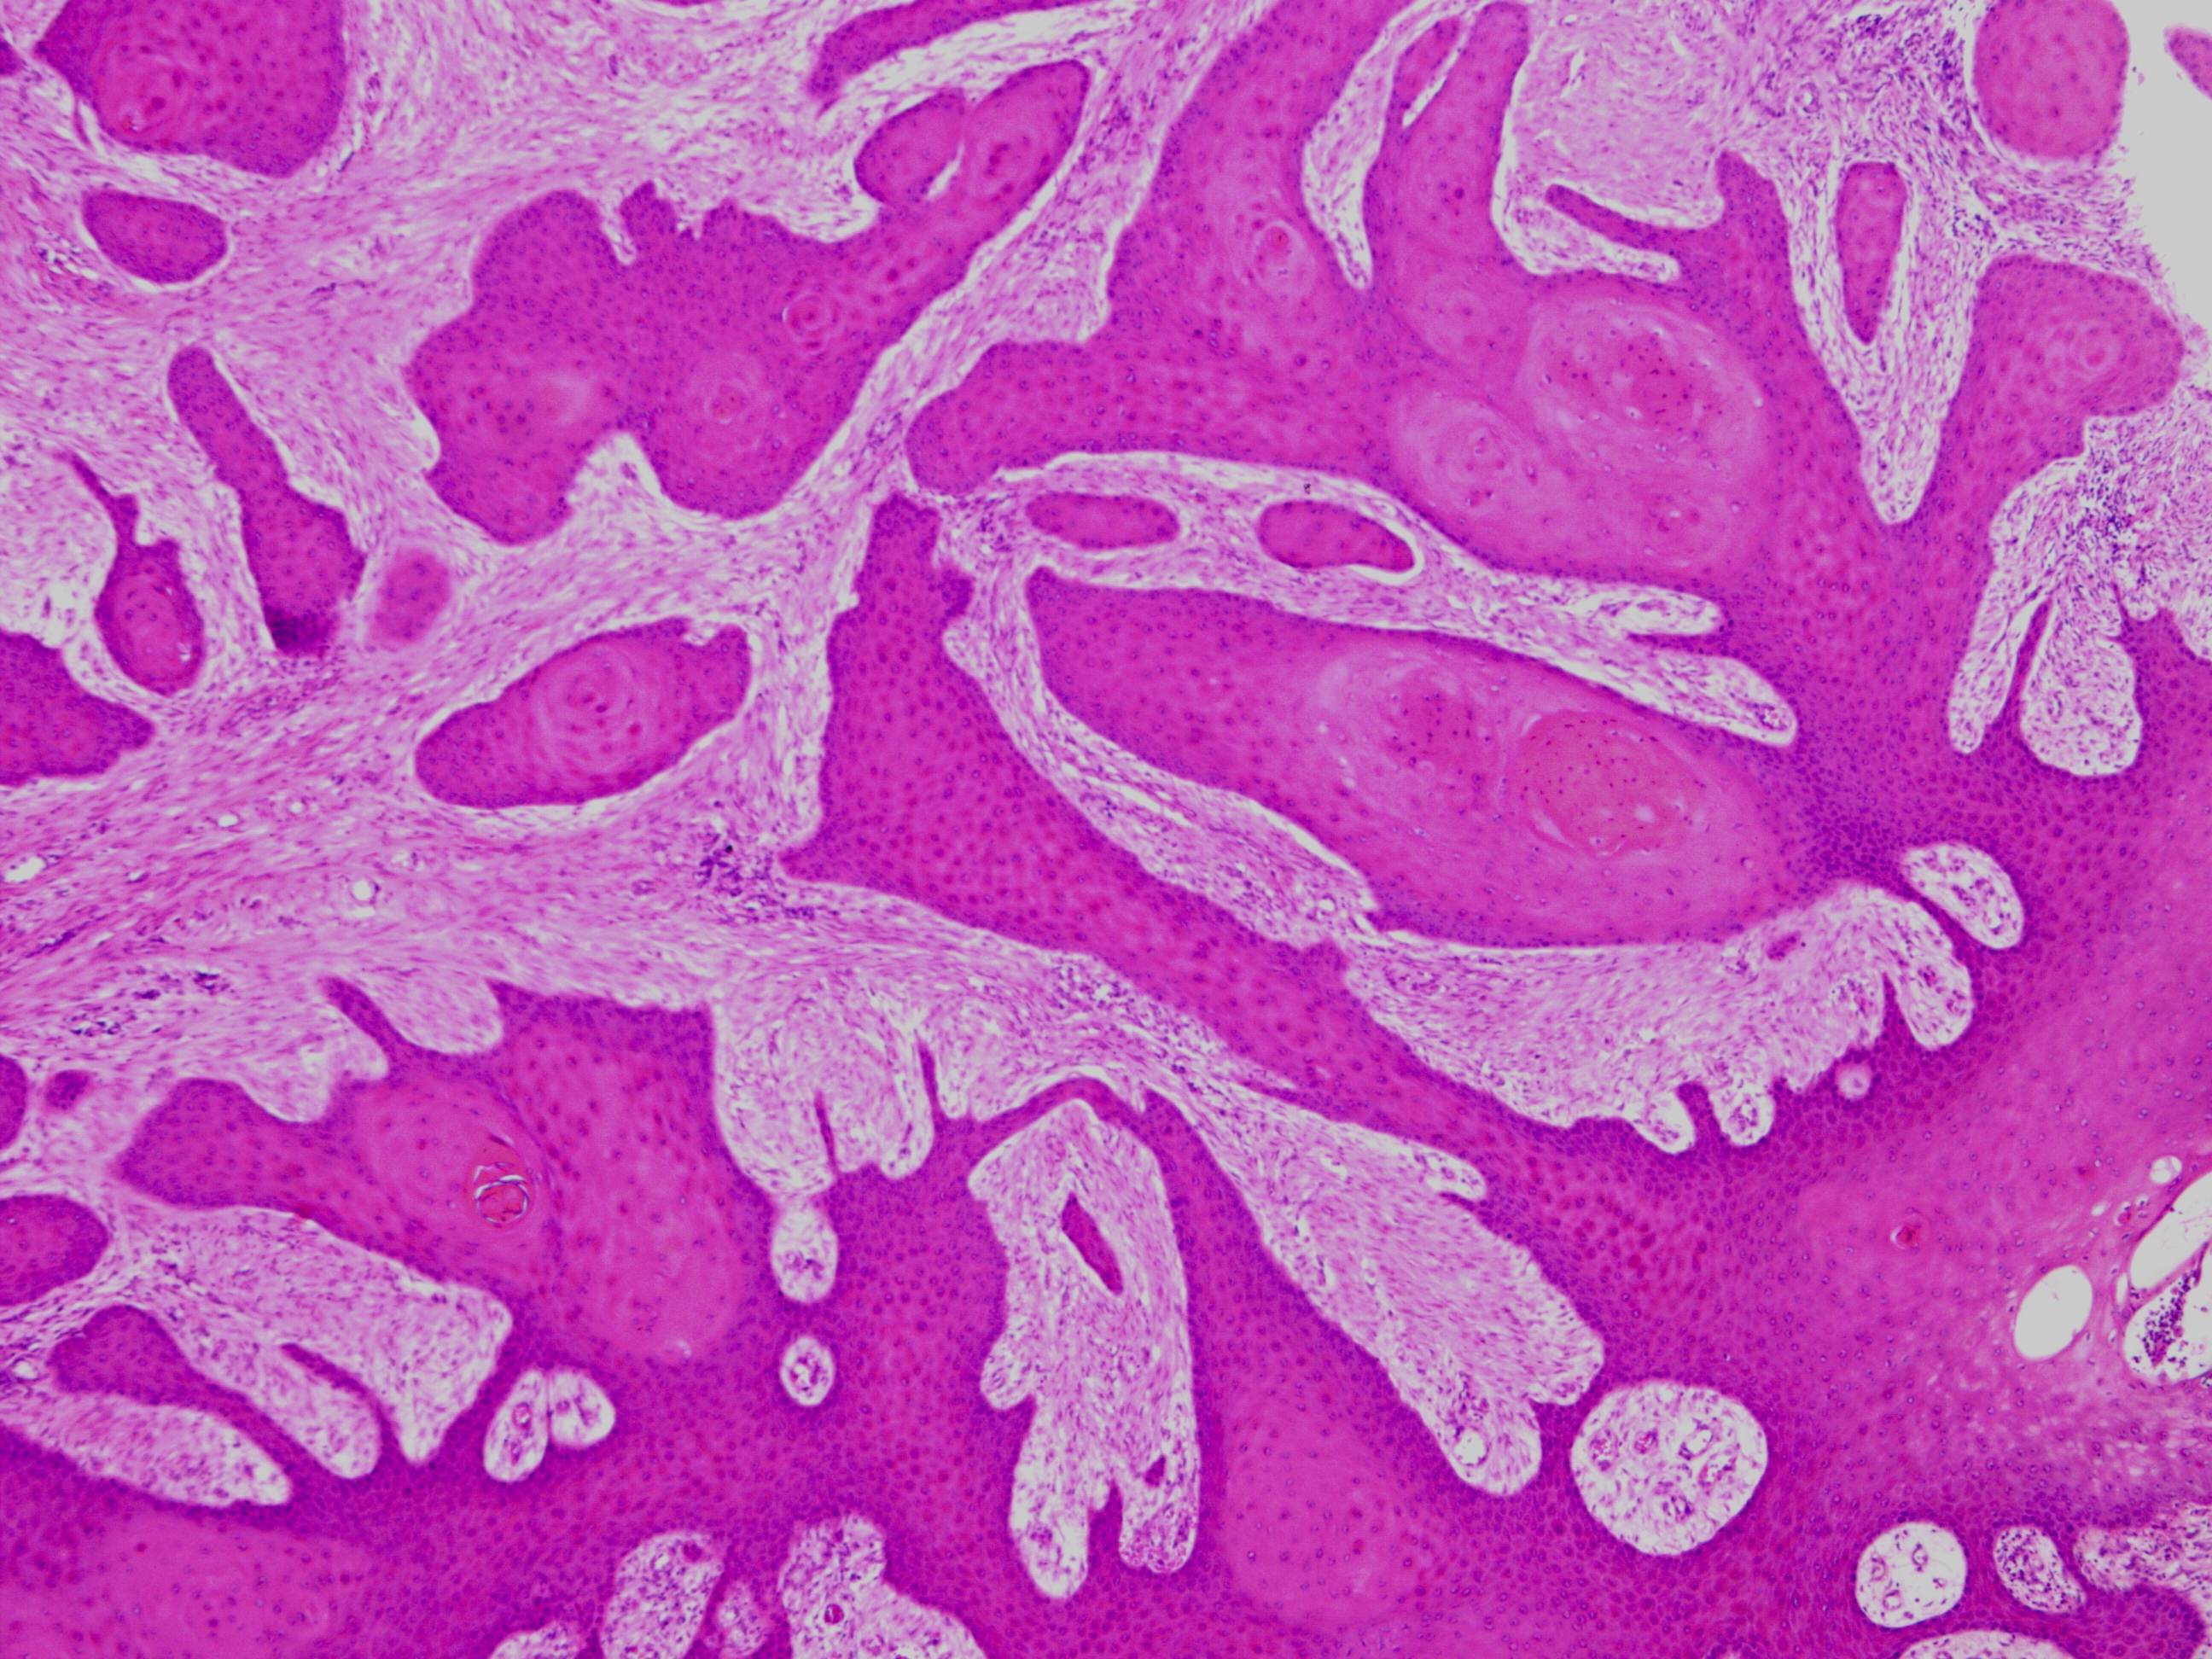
View 1: 4× objective.
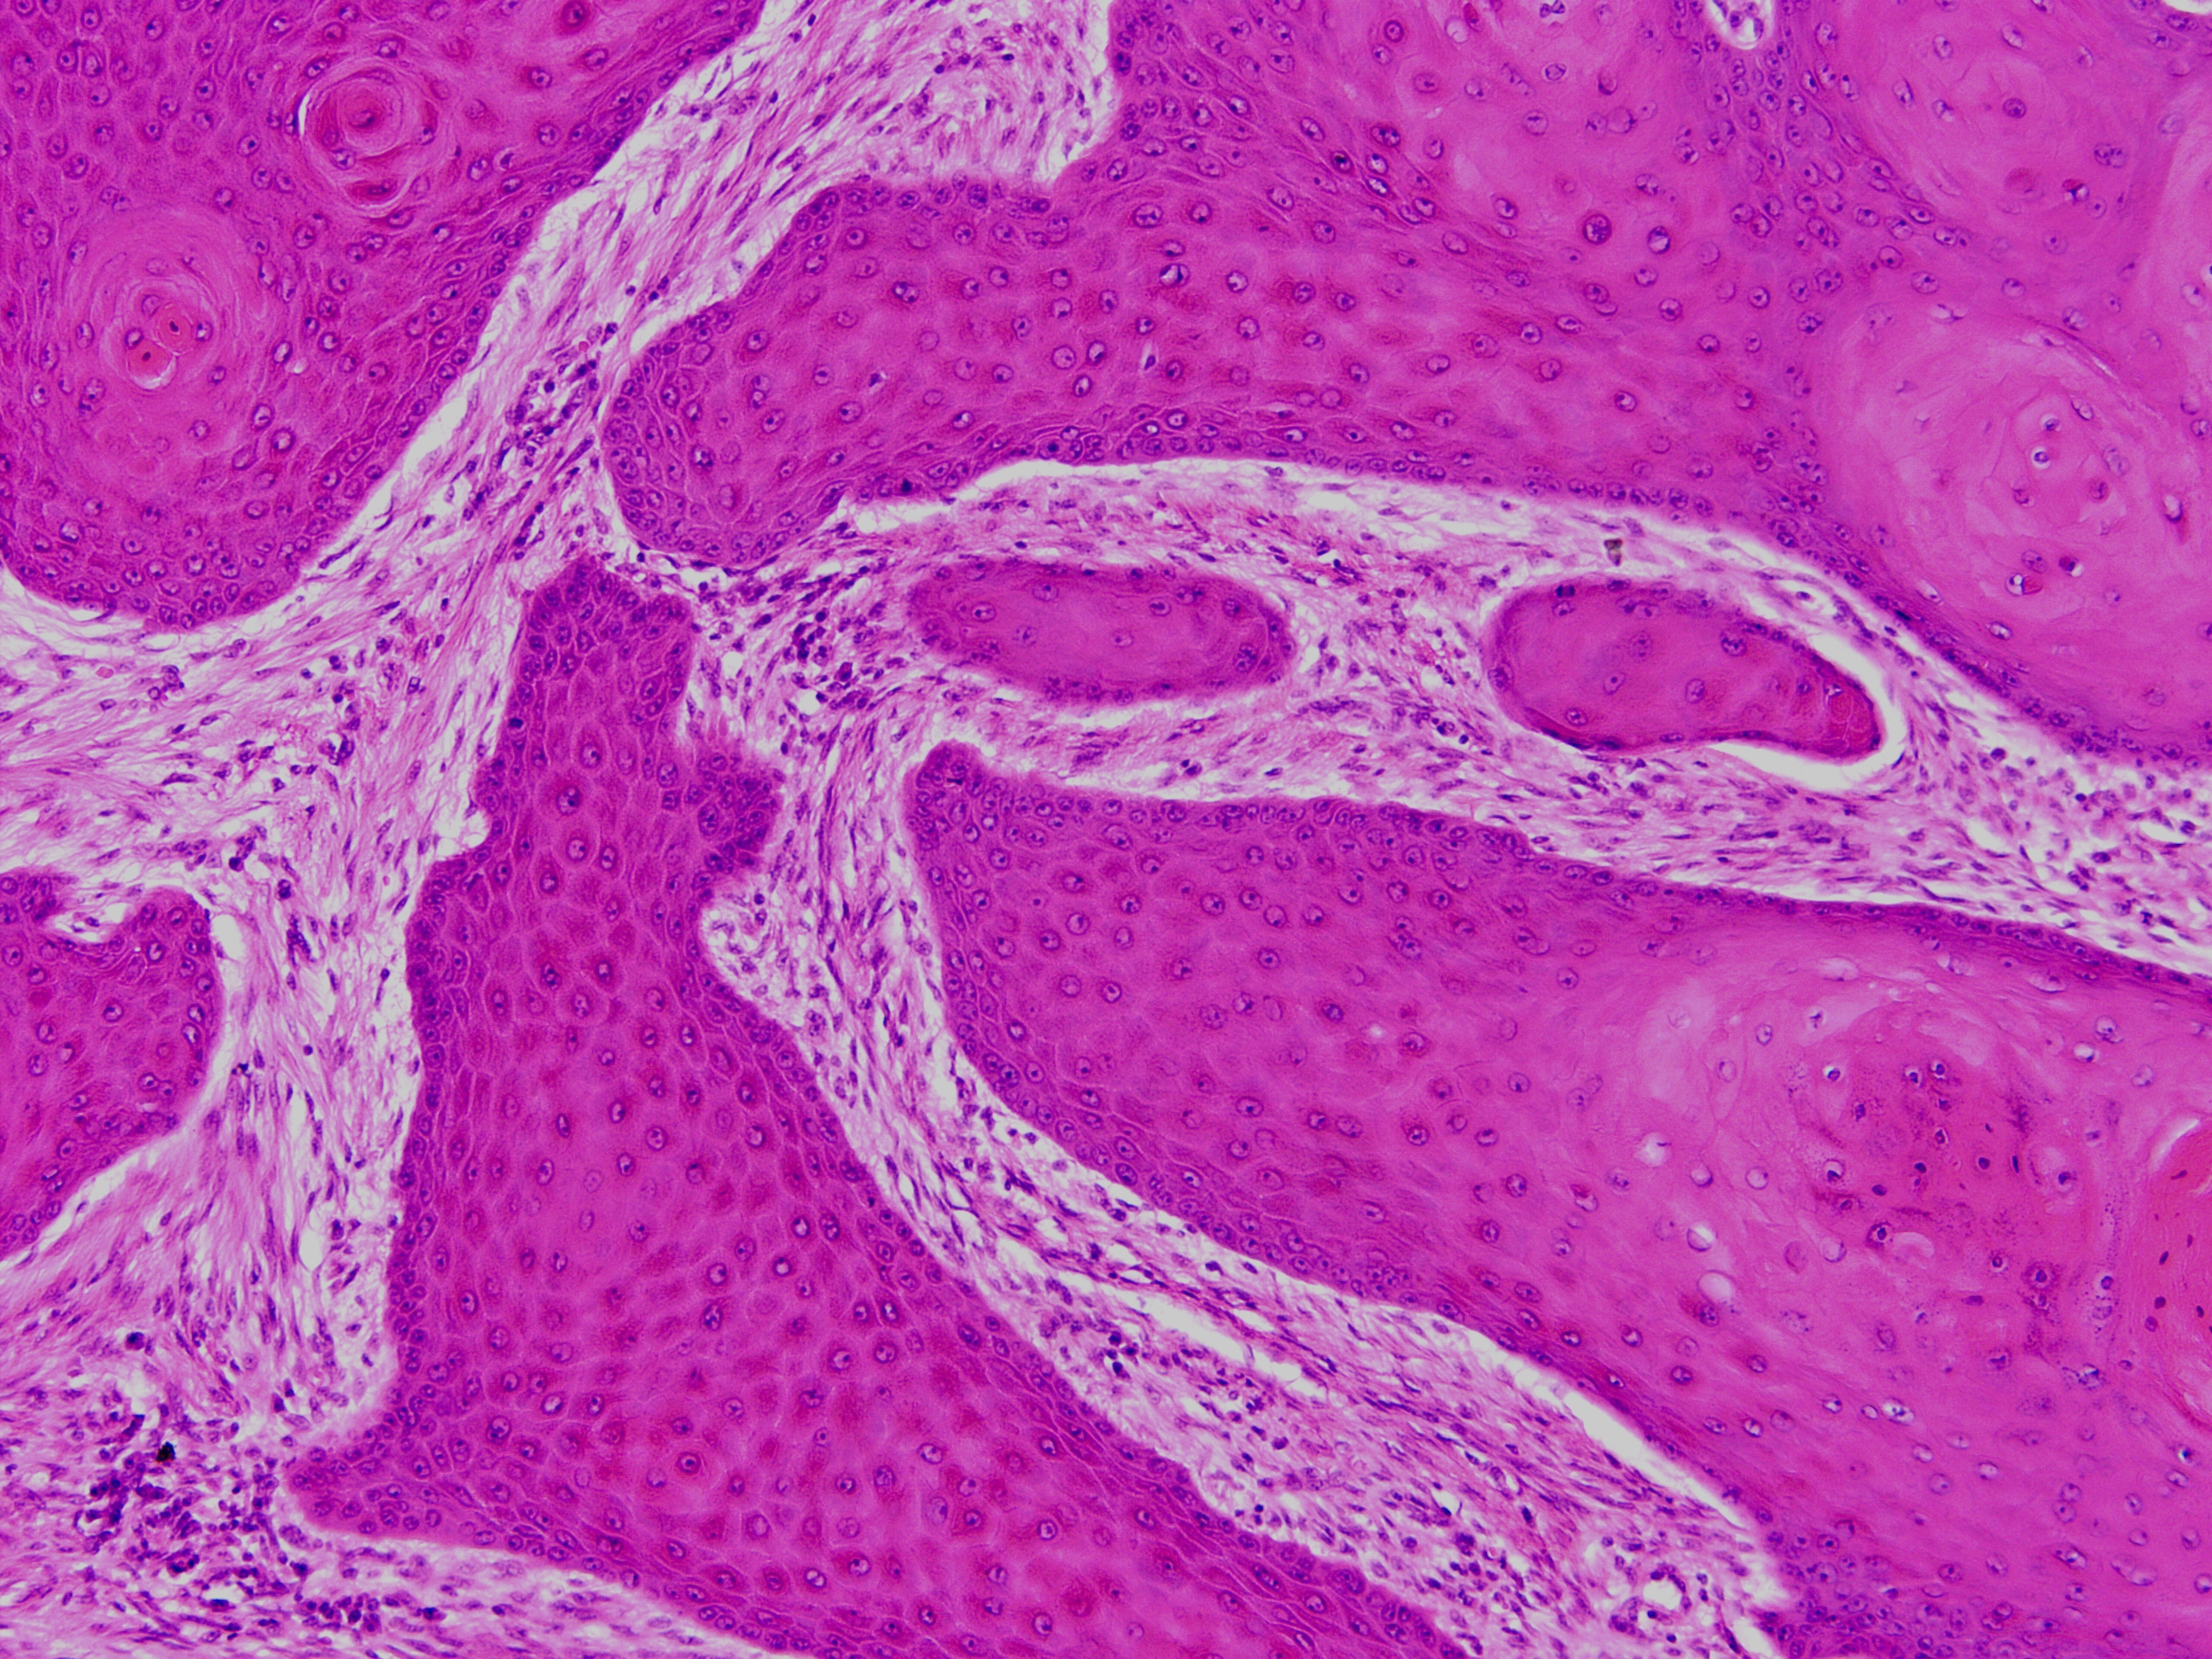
View 2: 10× objective.
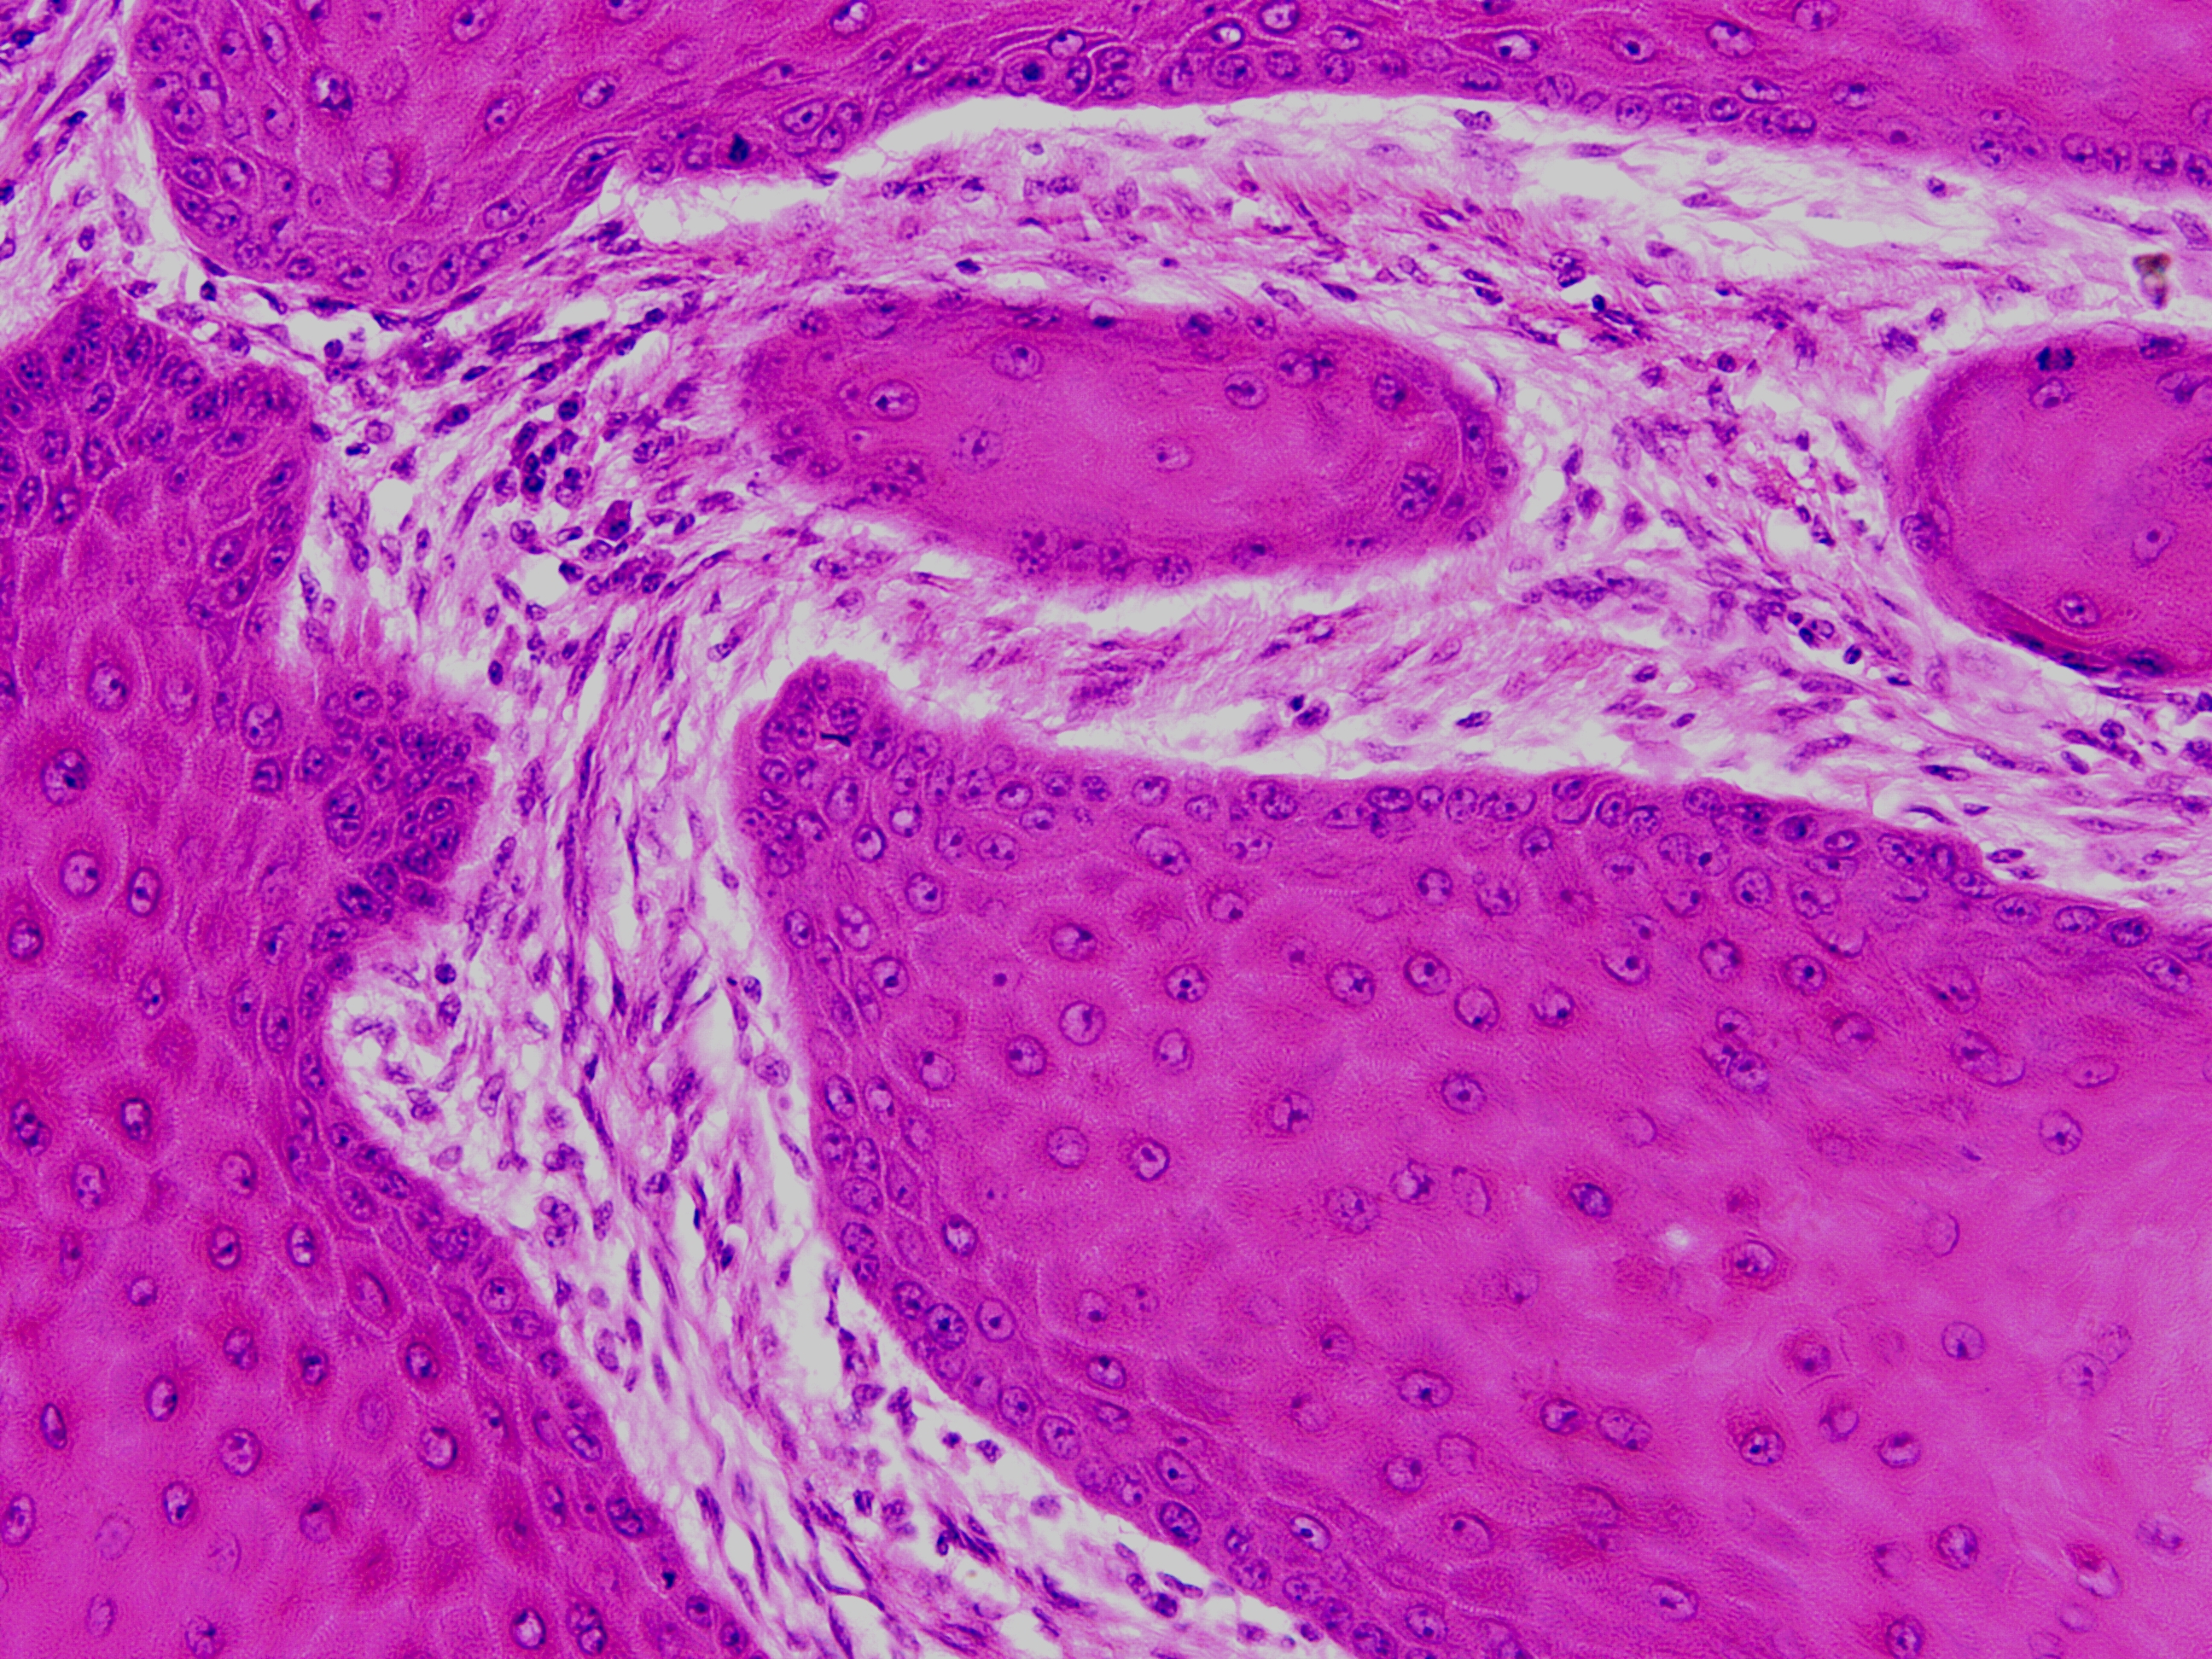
View 3: 20× objective.
Light microscopy, hematoxylin and eosin stain, tissue from the gingiva or jaw. In view is the central part of the tumor.
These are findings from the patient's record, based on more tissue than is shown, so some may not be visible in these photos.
The tumor was diagnosed as well differentiated oral squamous cell carcinoma. There is no record of vascular invasion, perineural invasion or metastasis to head and neck lymph nodes. The surgical margin was recorded as negative.